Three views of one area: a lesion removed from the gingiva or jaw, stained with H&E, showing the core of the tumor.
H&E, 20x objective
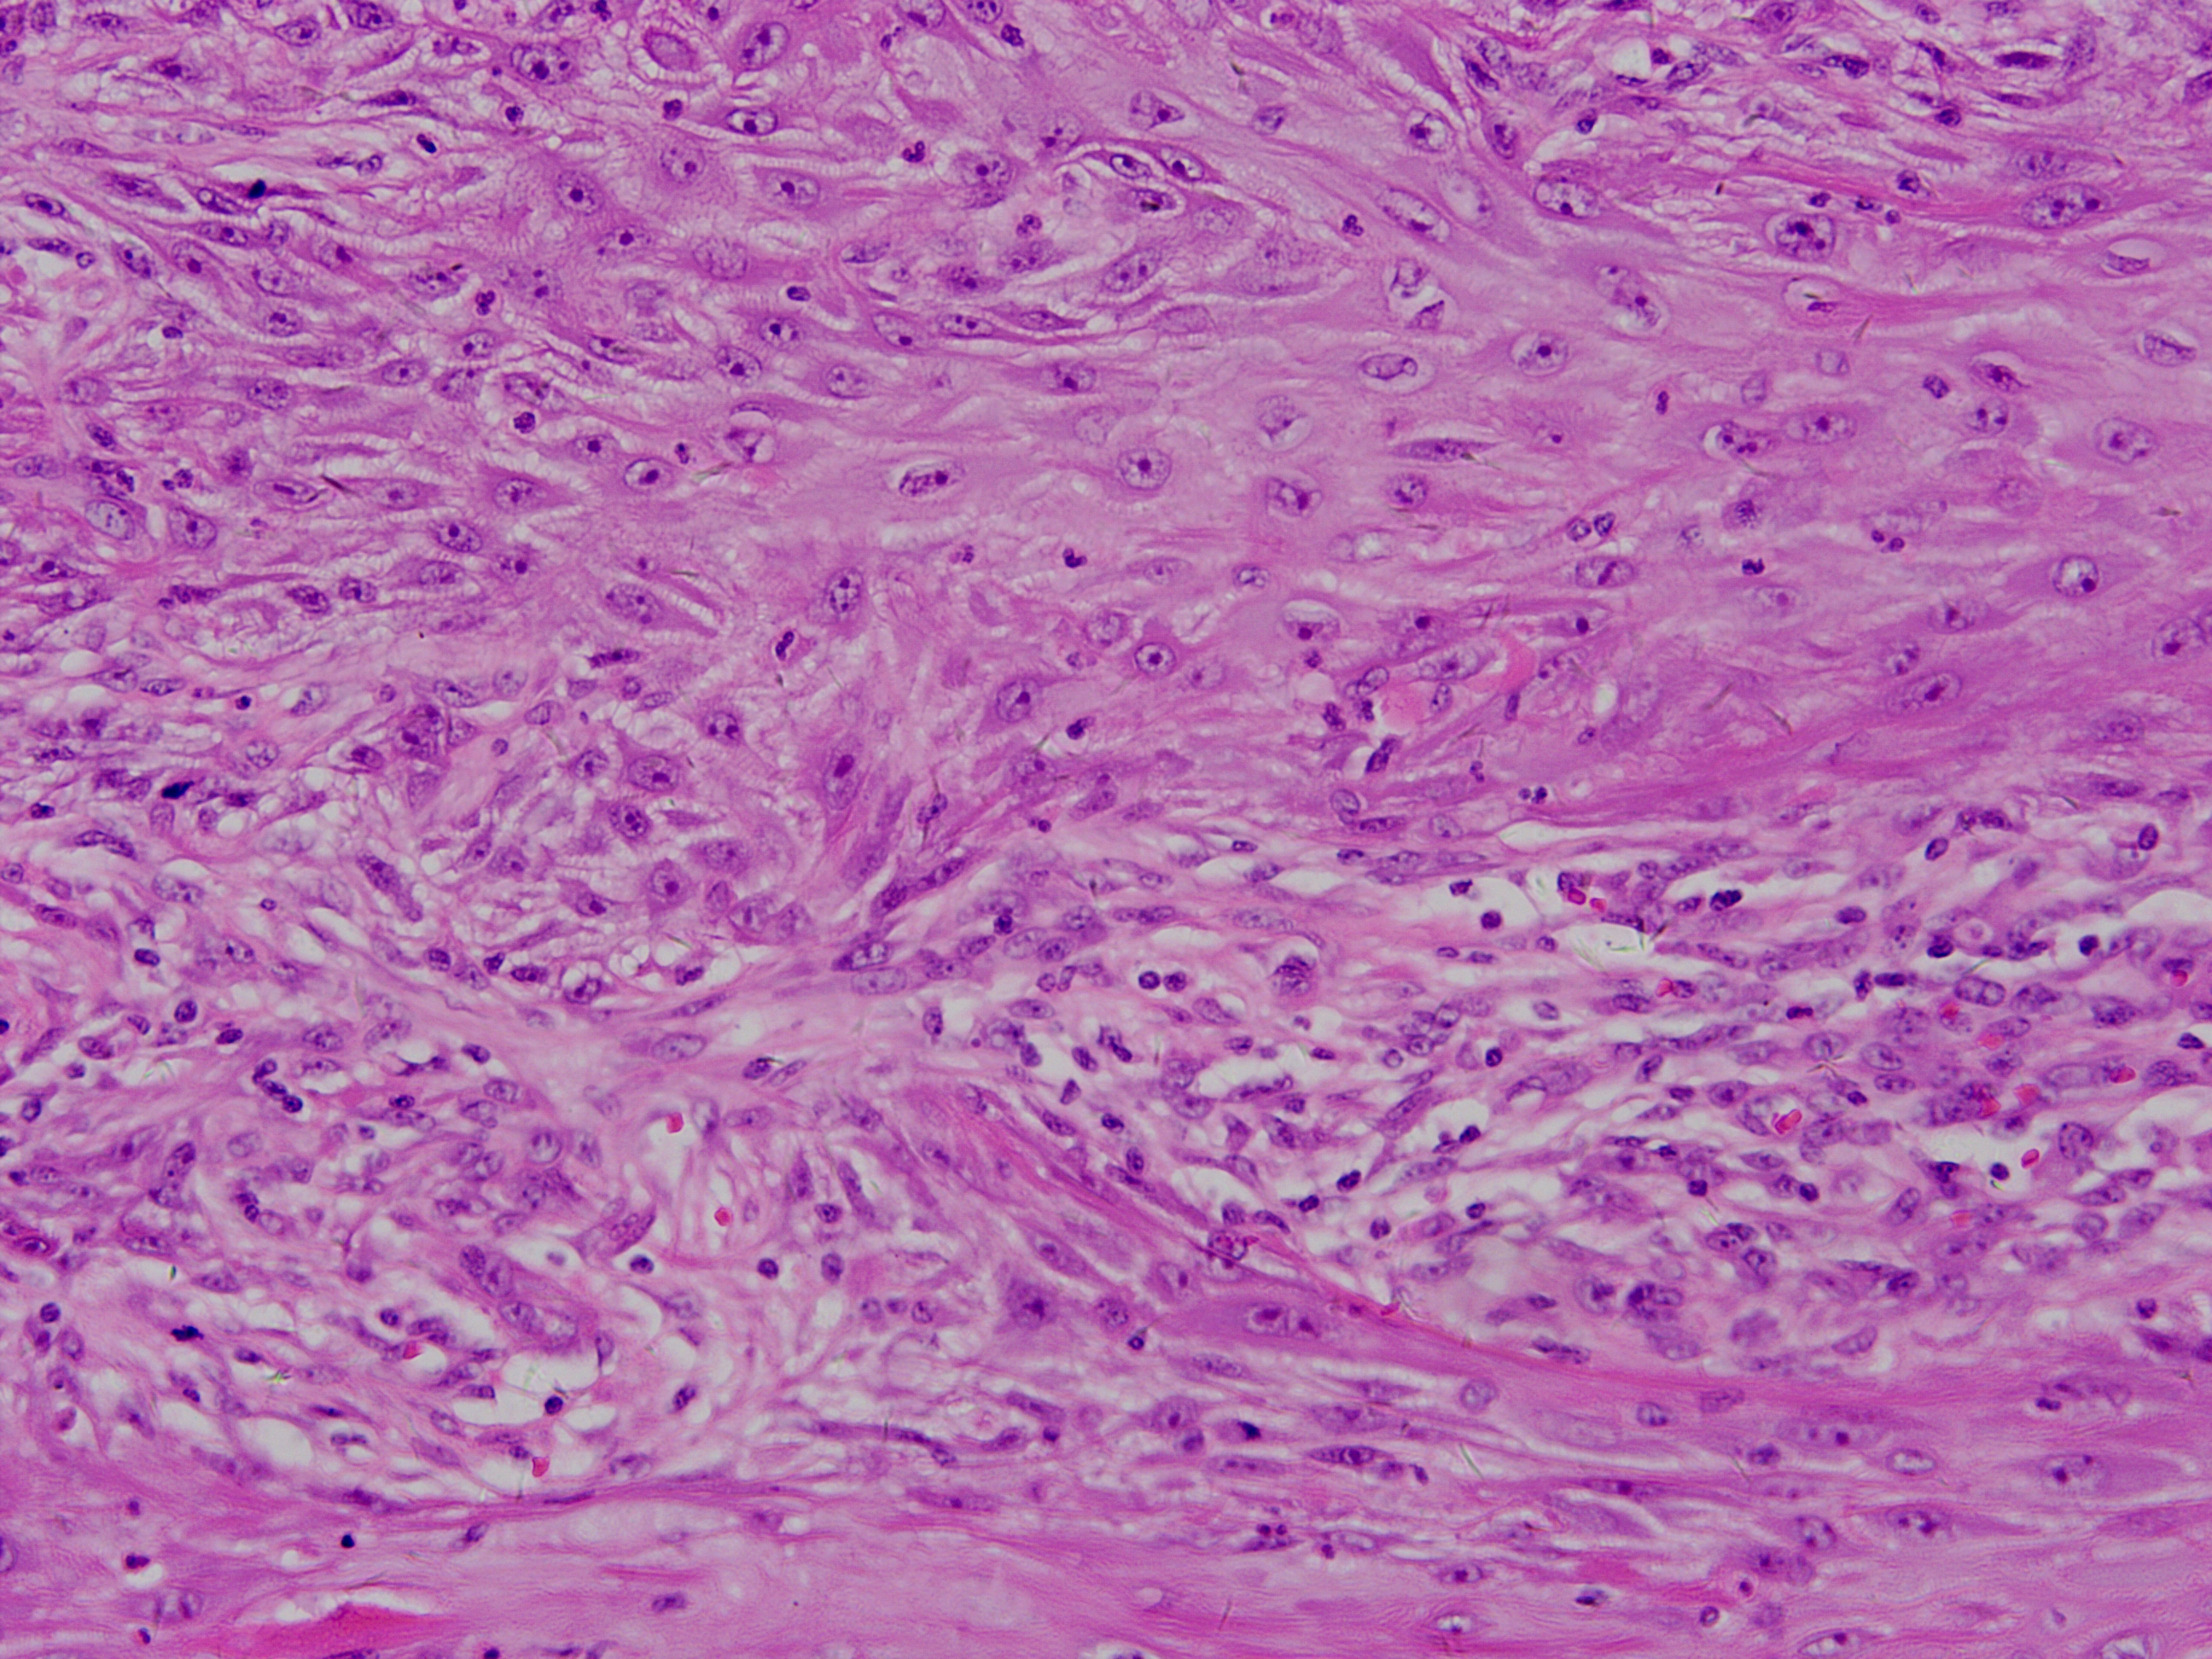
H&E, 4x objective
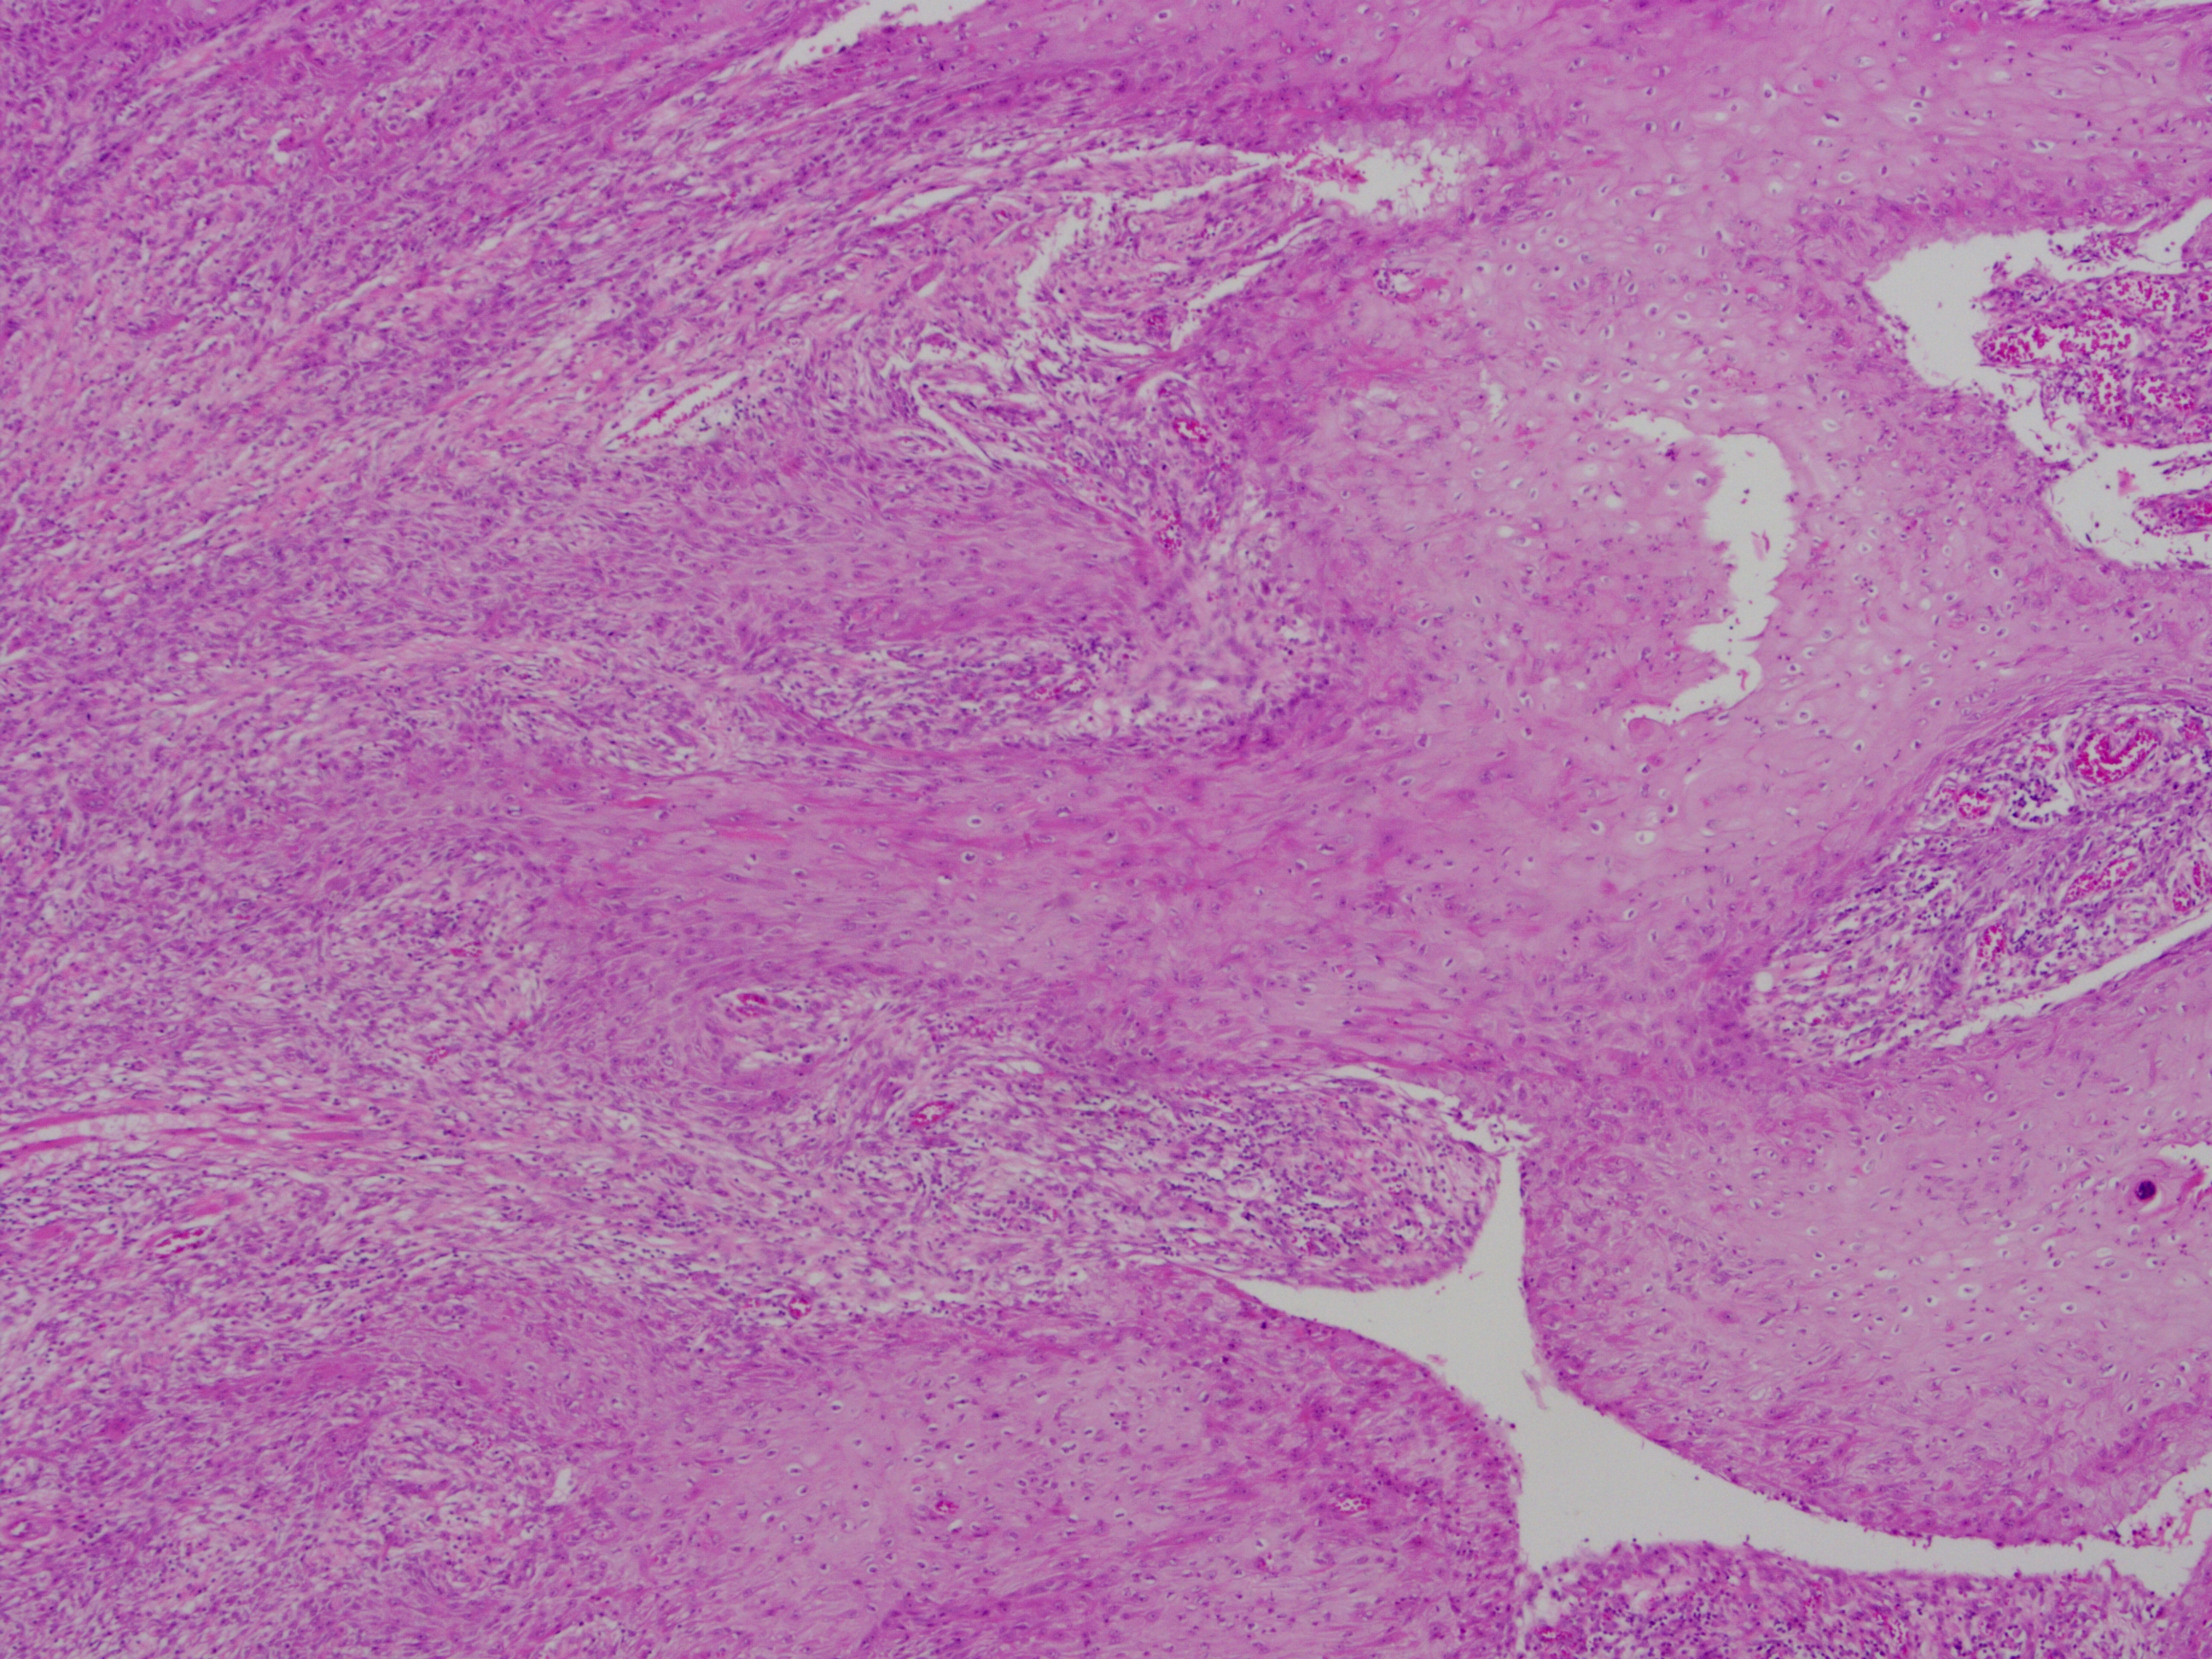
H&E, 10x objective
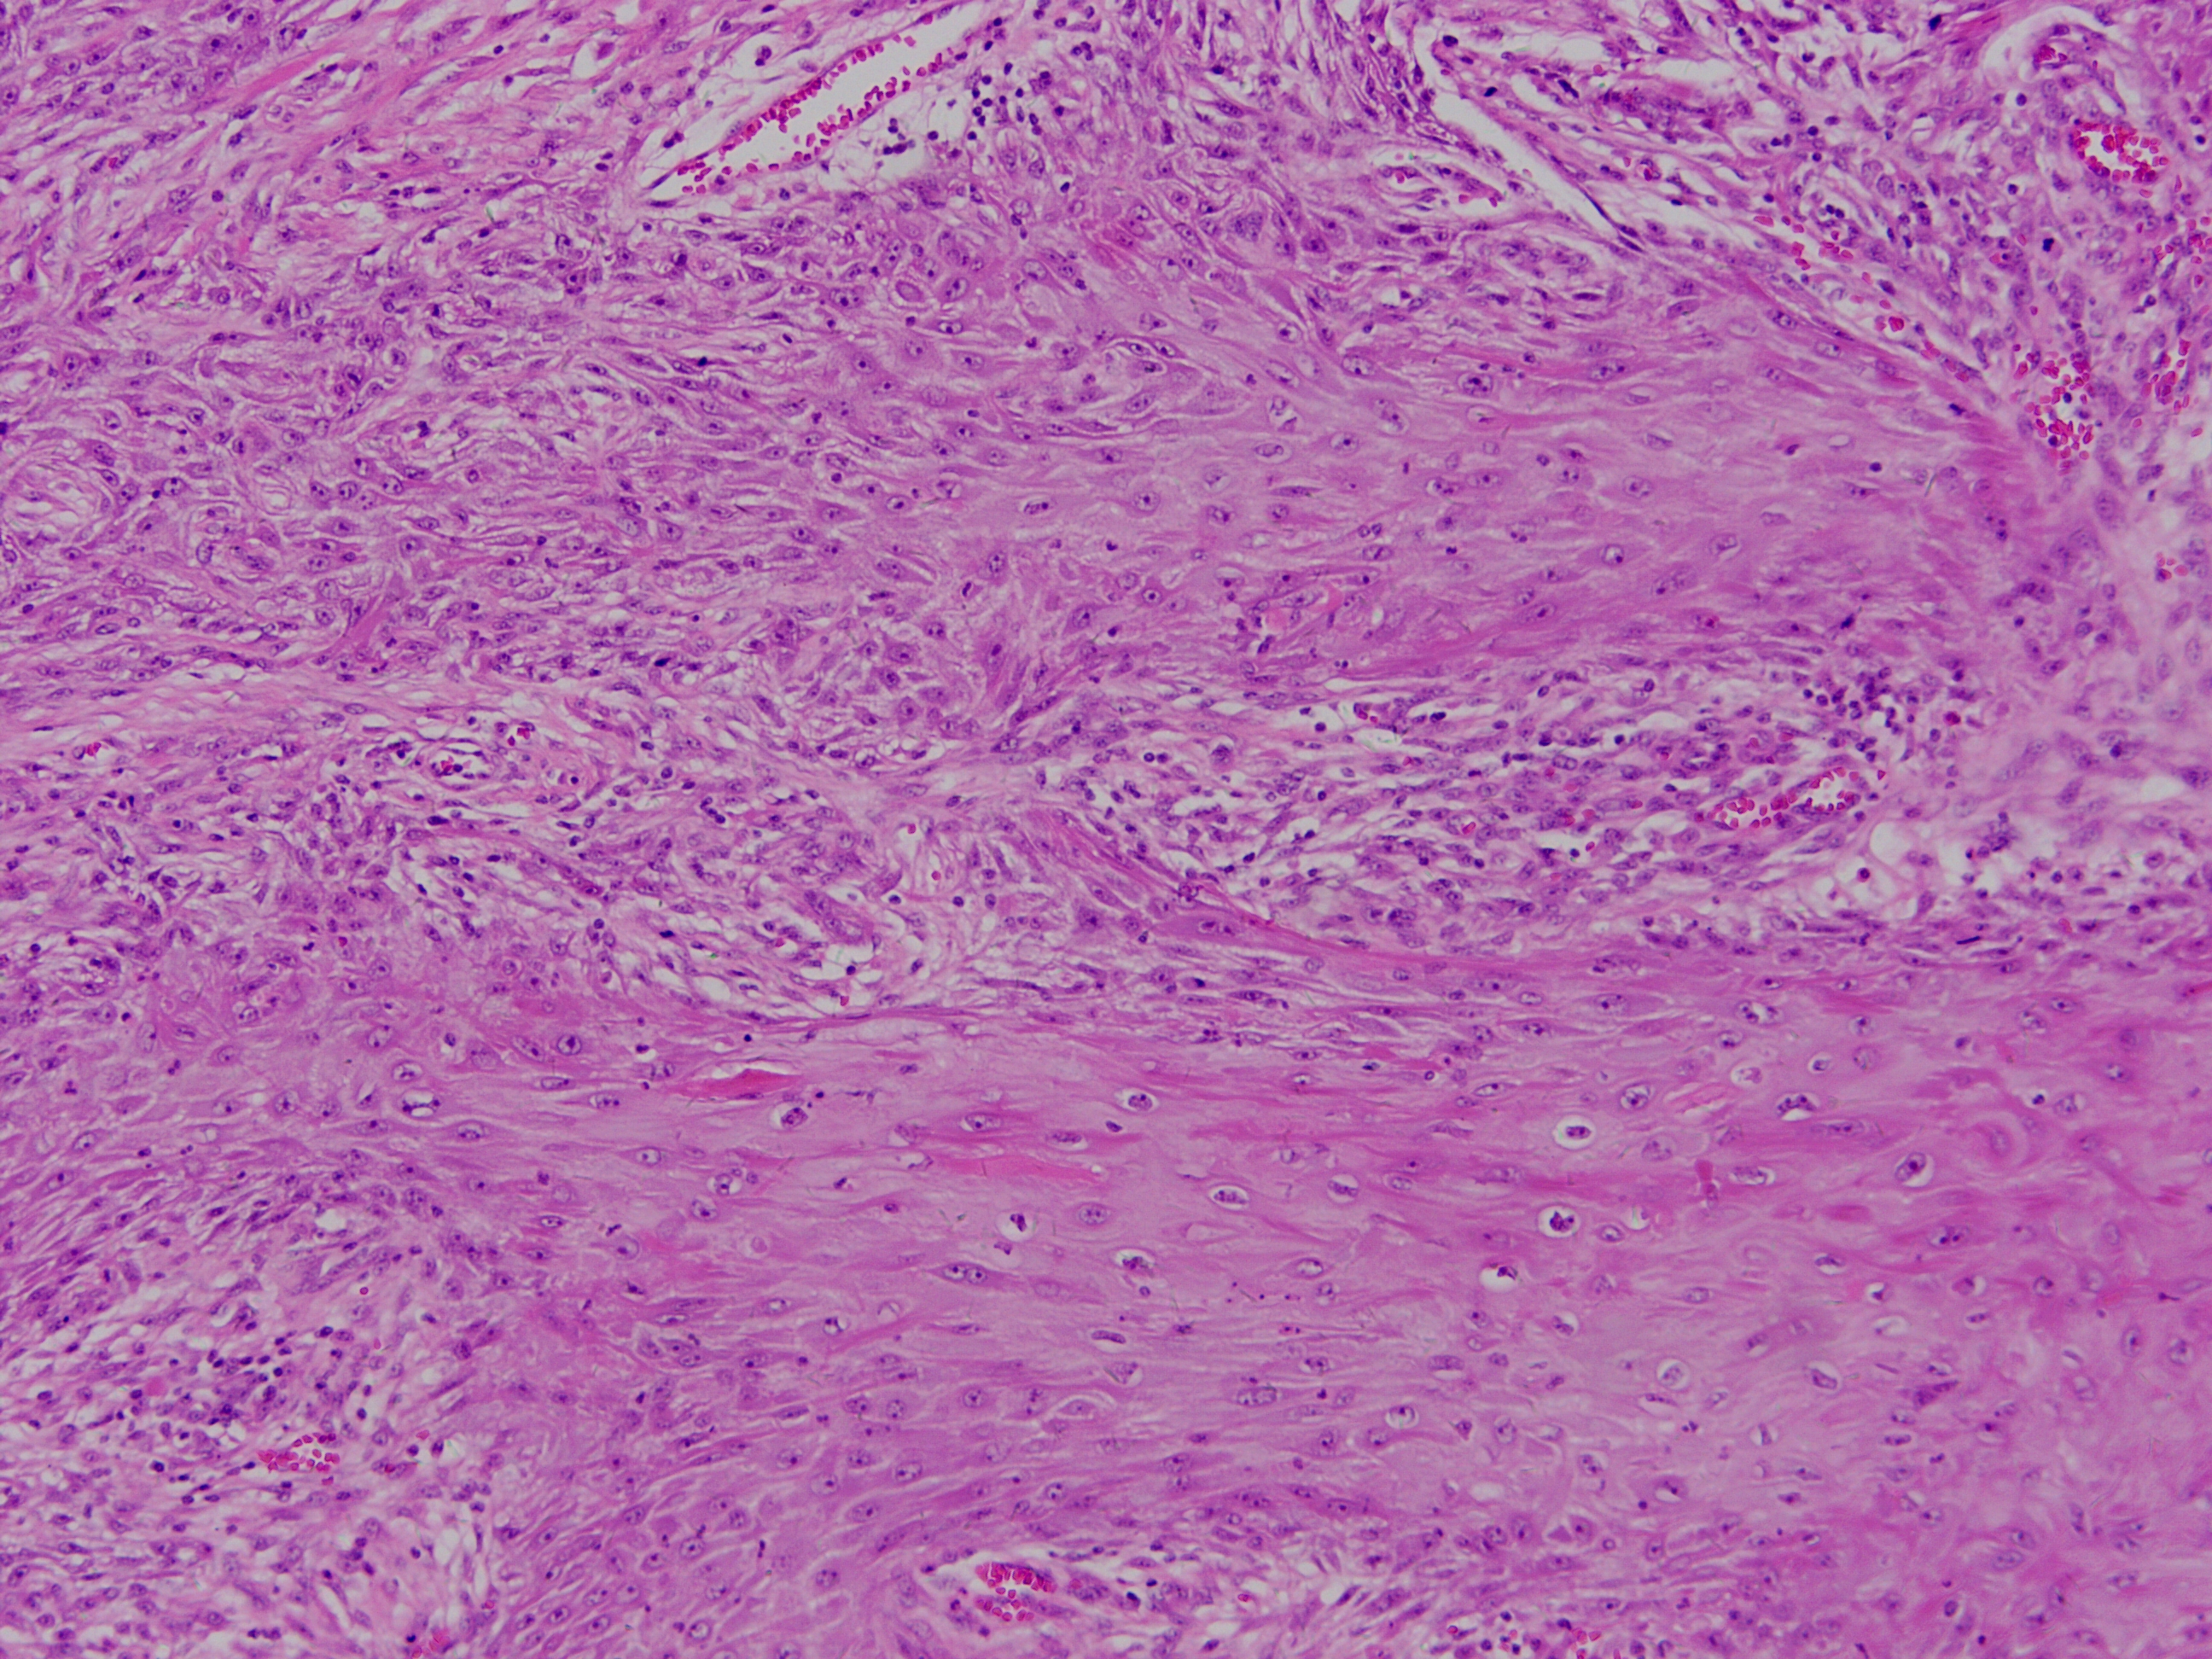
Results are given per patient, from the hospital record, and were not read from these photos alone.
The diagnosis is moderately differentiated squamous cell carcinoma of the gingiva or jaw. The record does not list vascular invasion, perineural invasion or regional lymph node metastasis. The resection margin was recorded as clear of tumor.